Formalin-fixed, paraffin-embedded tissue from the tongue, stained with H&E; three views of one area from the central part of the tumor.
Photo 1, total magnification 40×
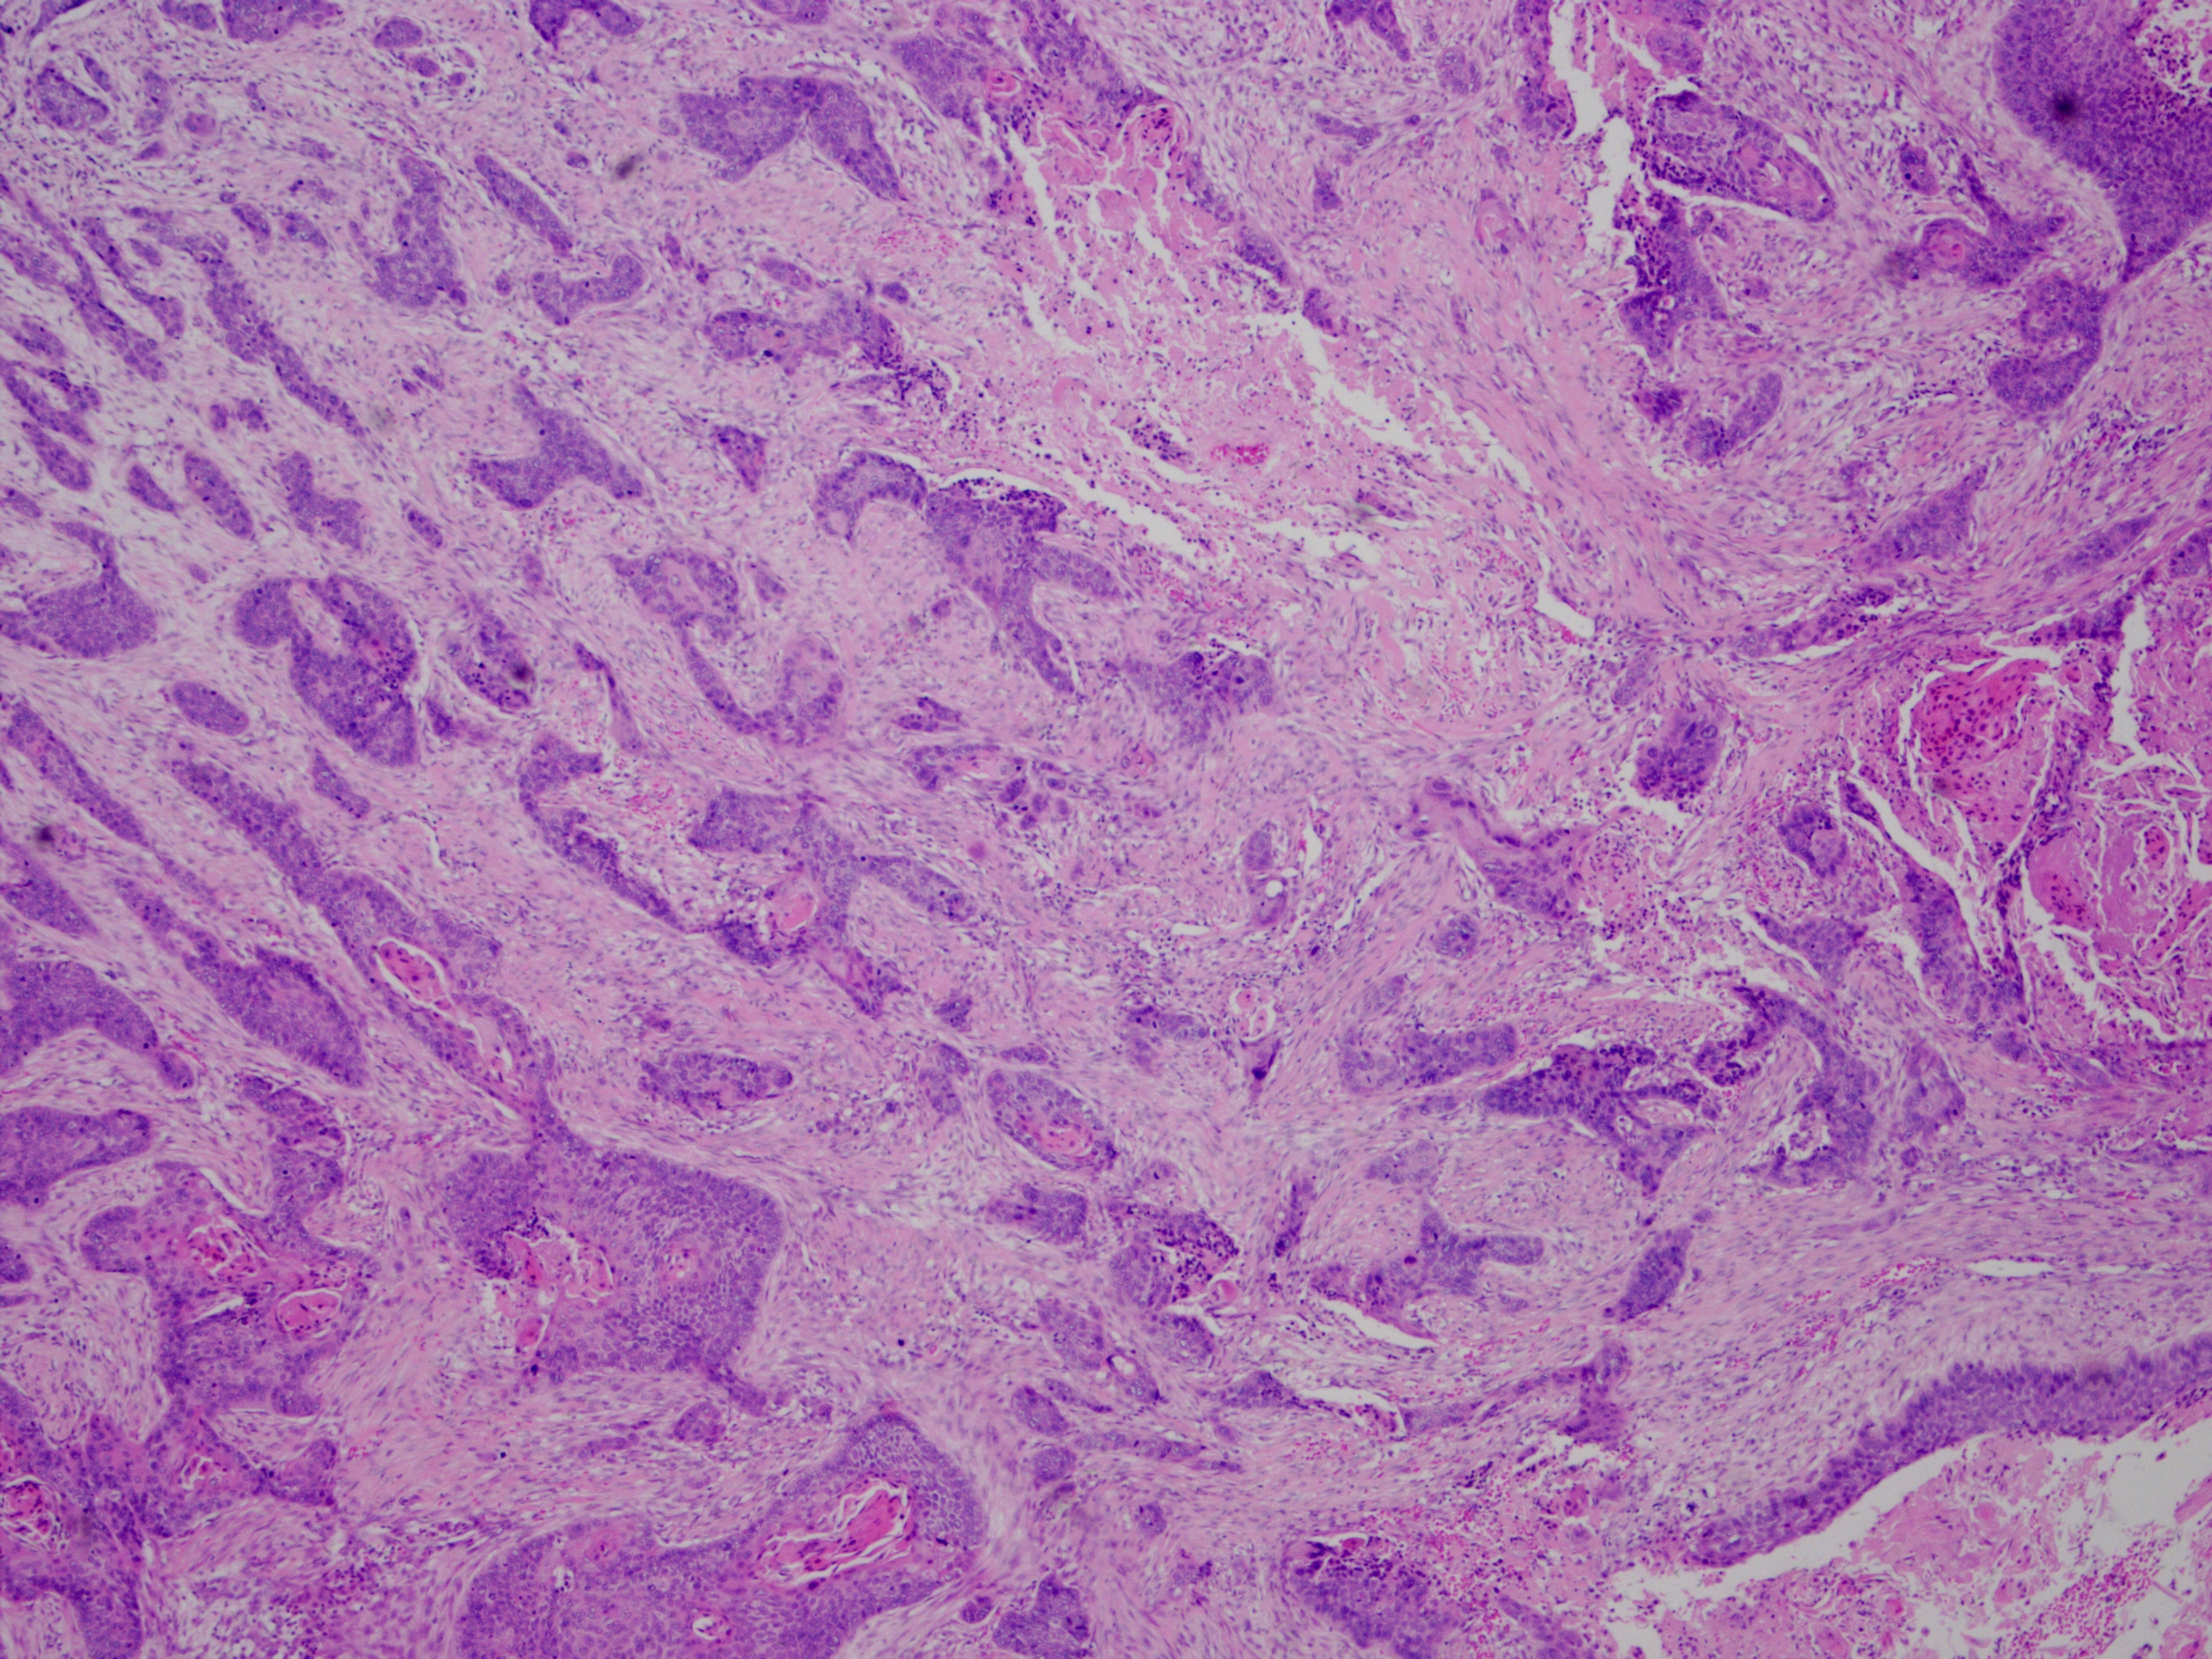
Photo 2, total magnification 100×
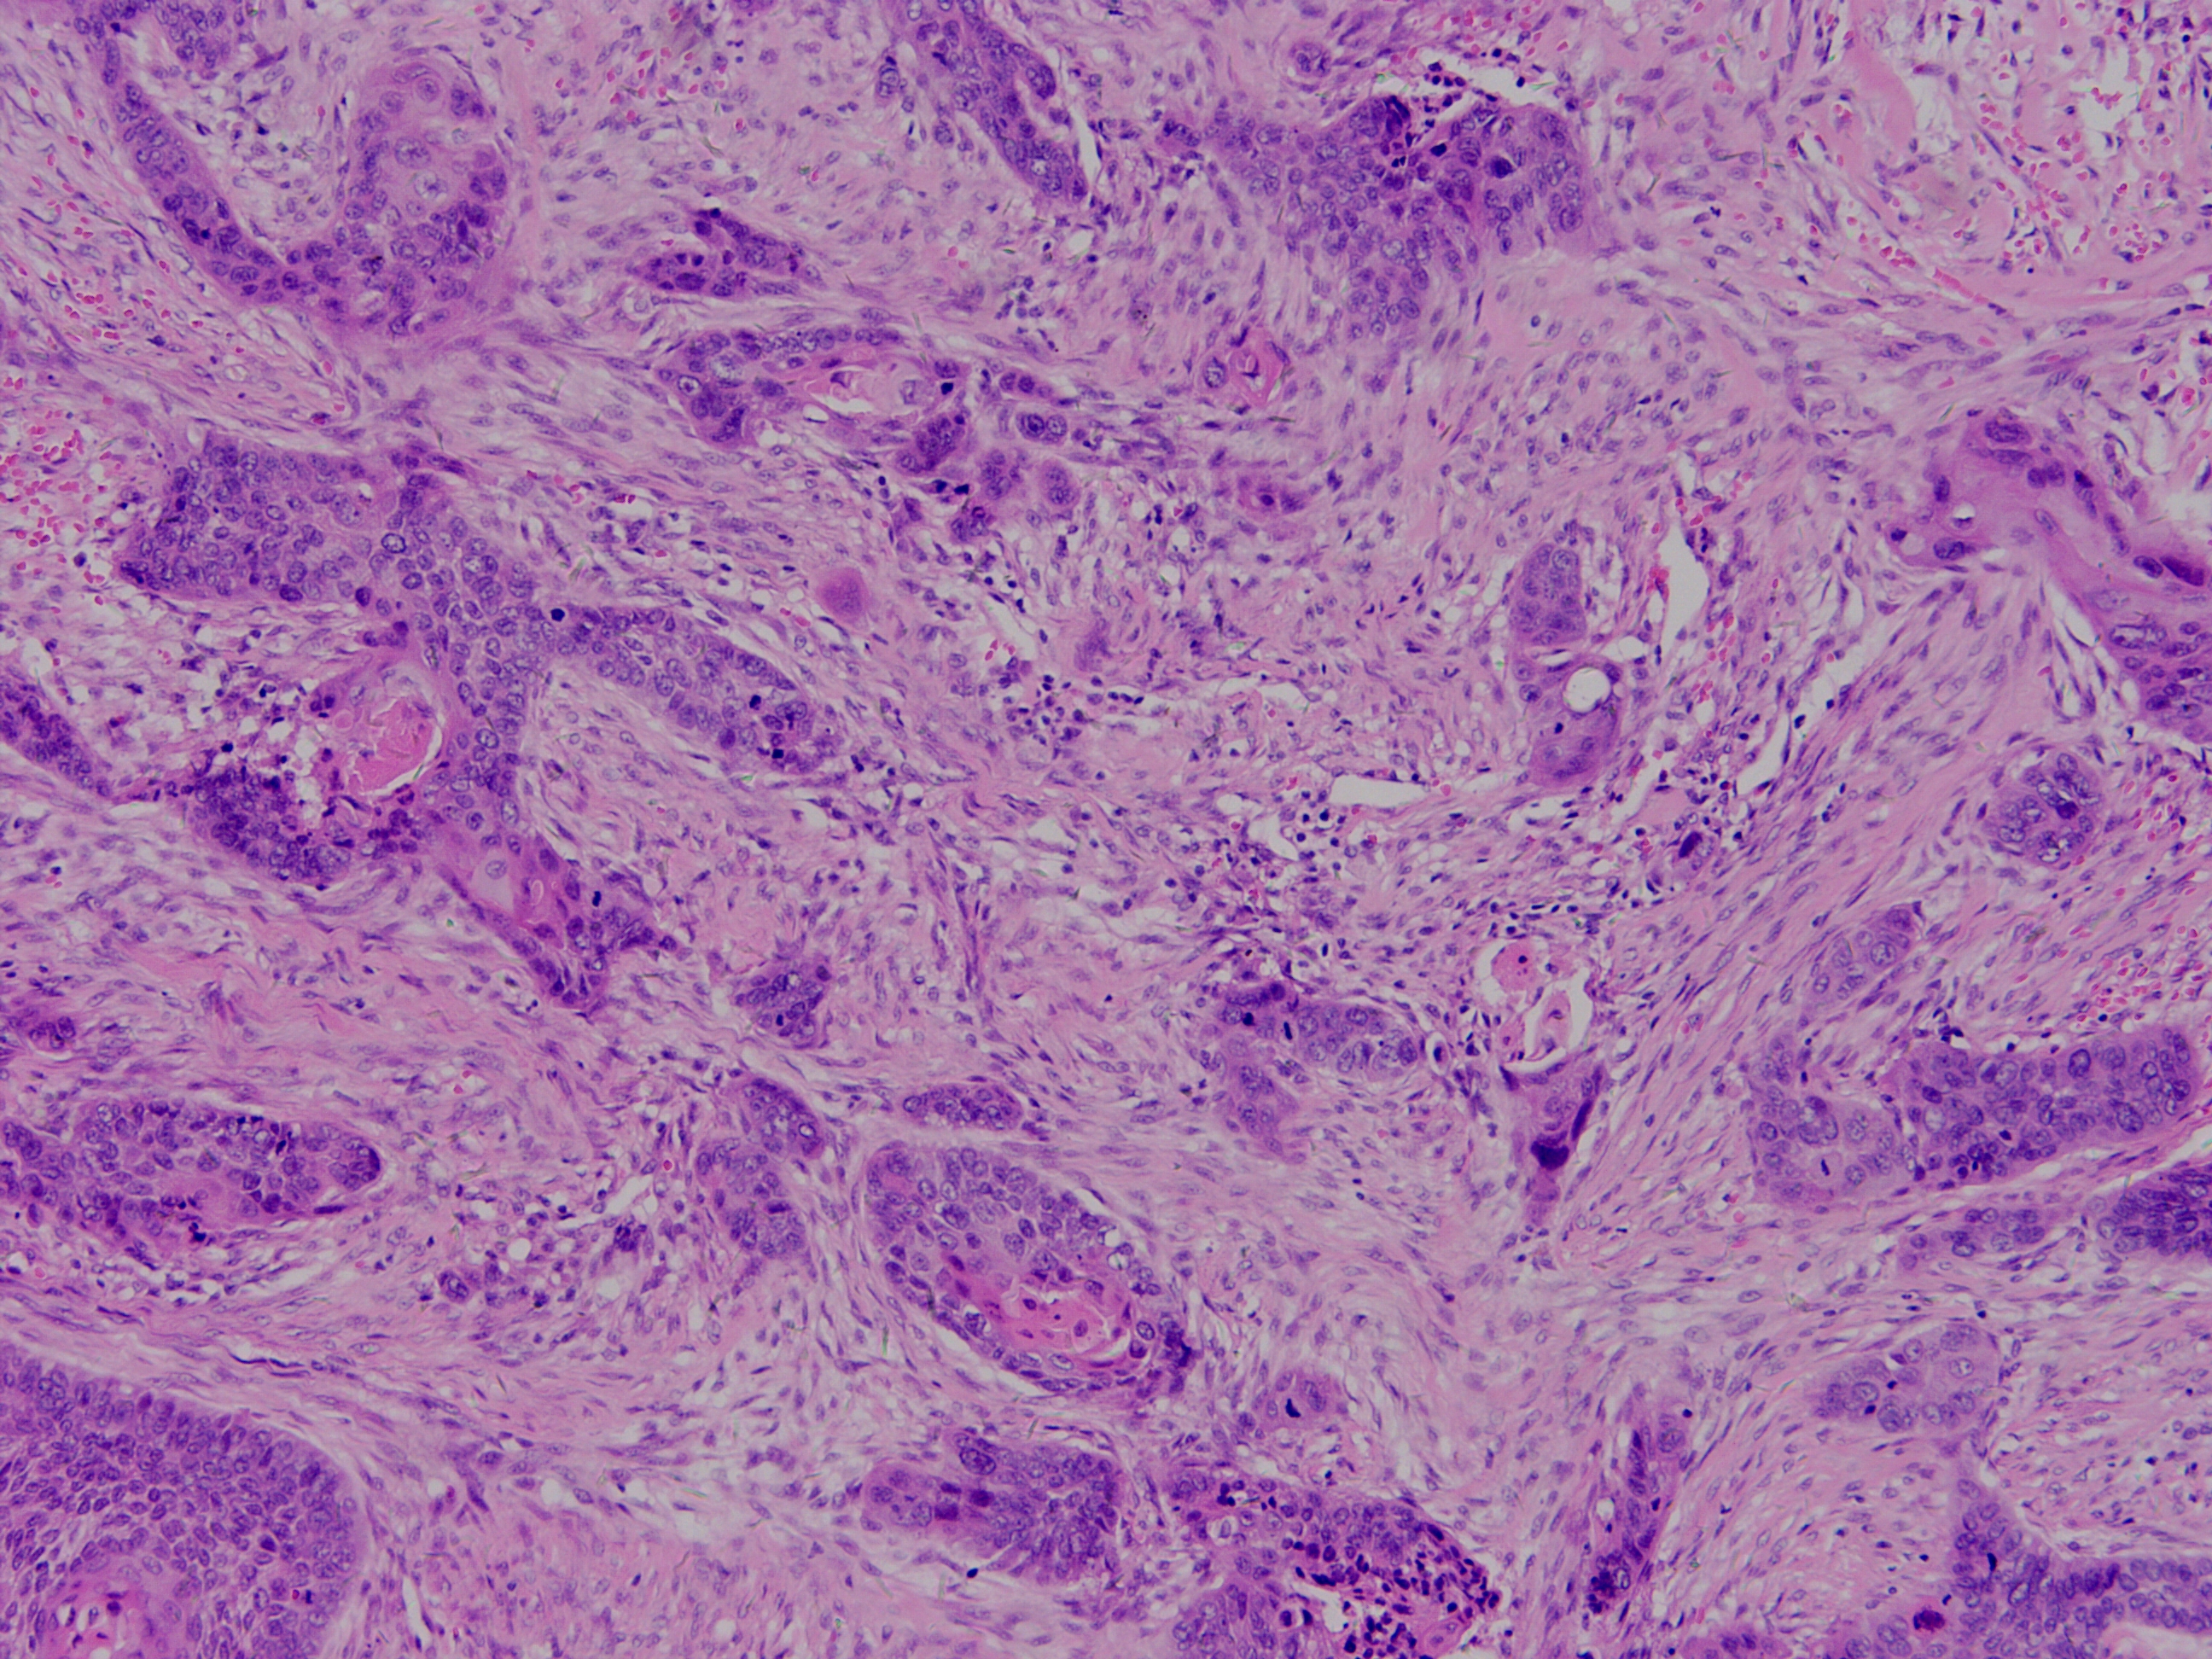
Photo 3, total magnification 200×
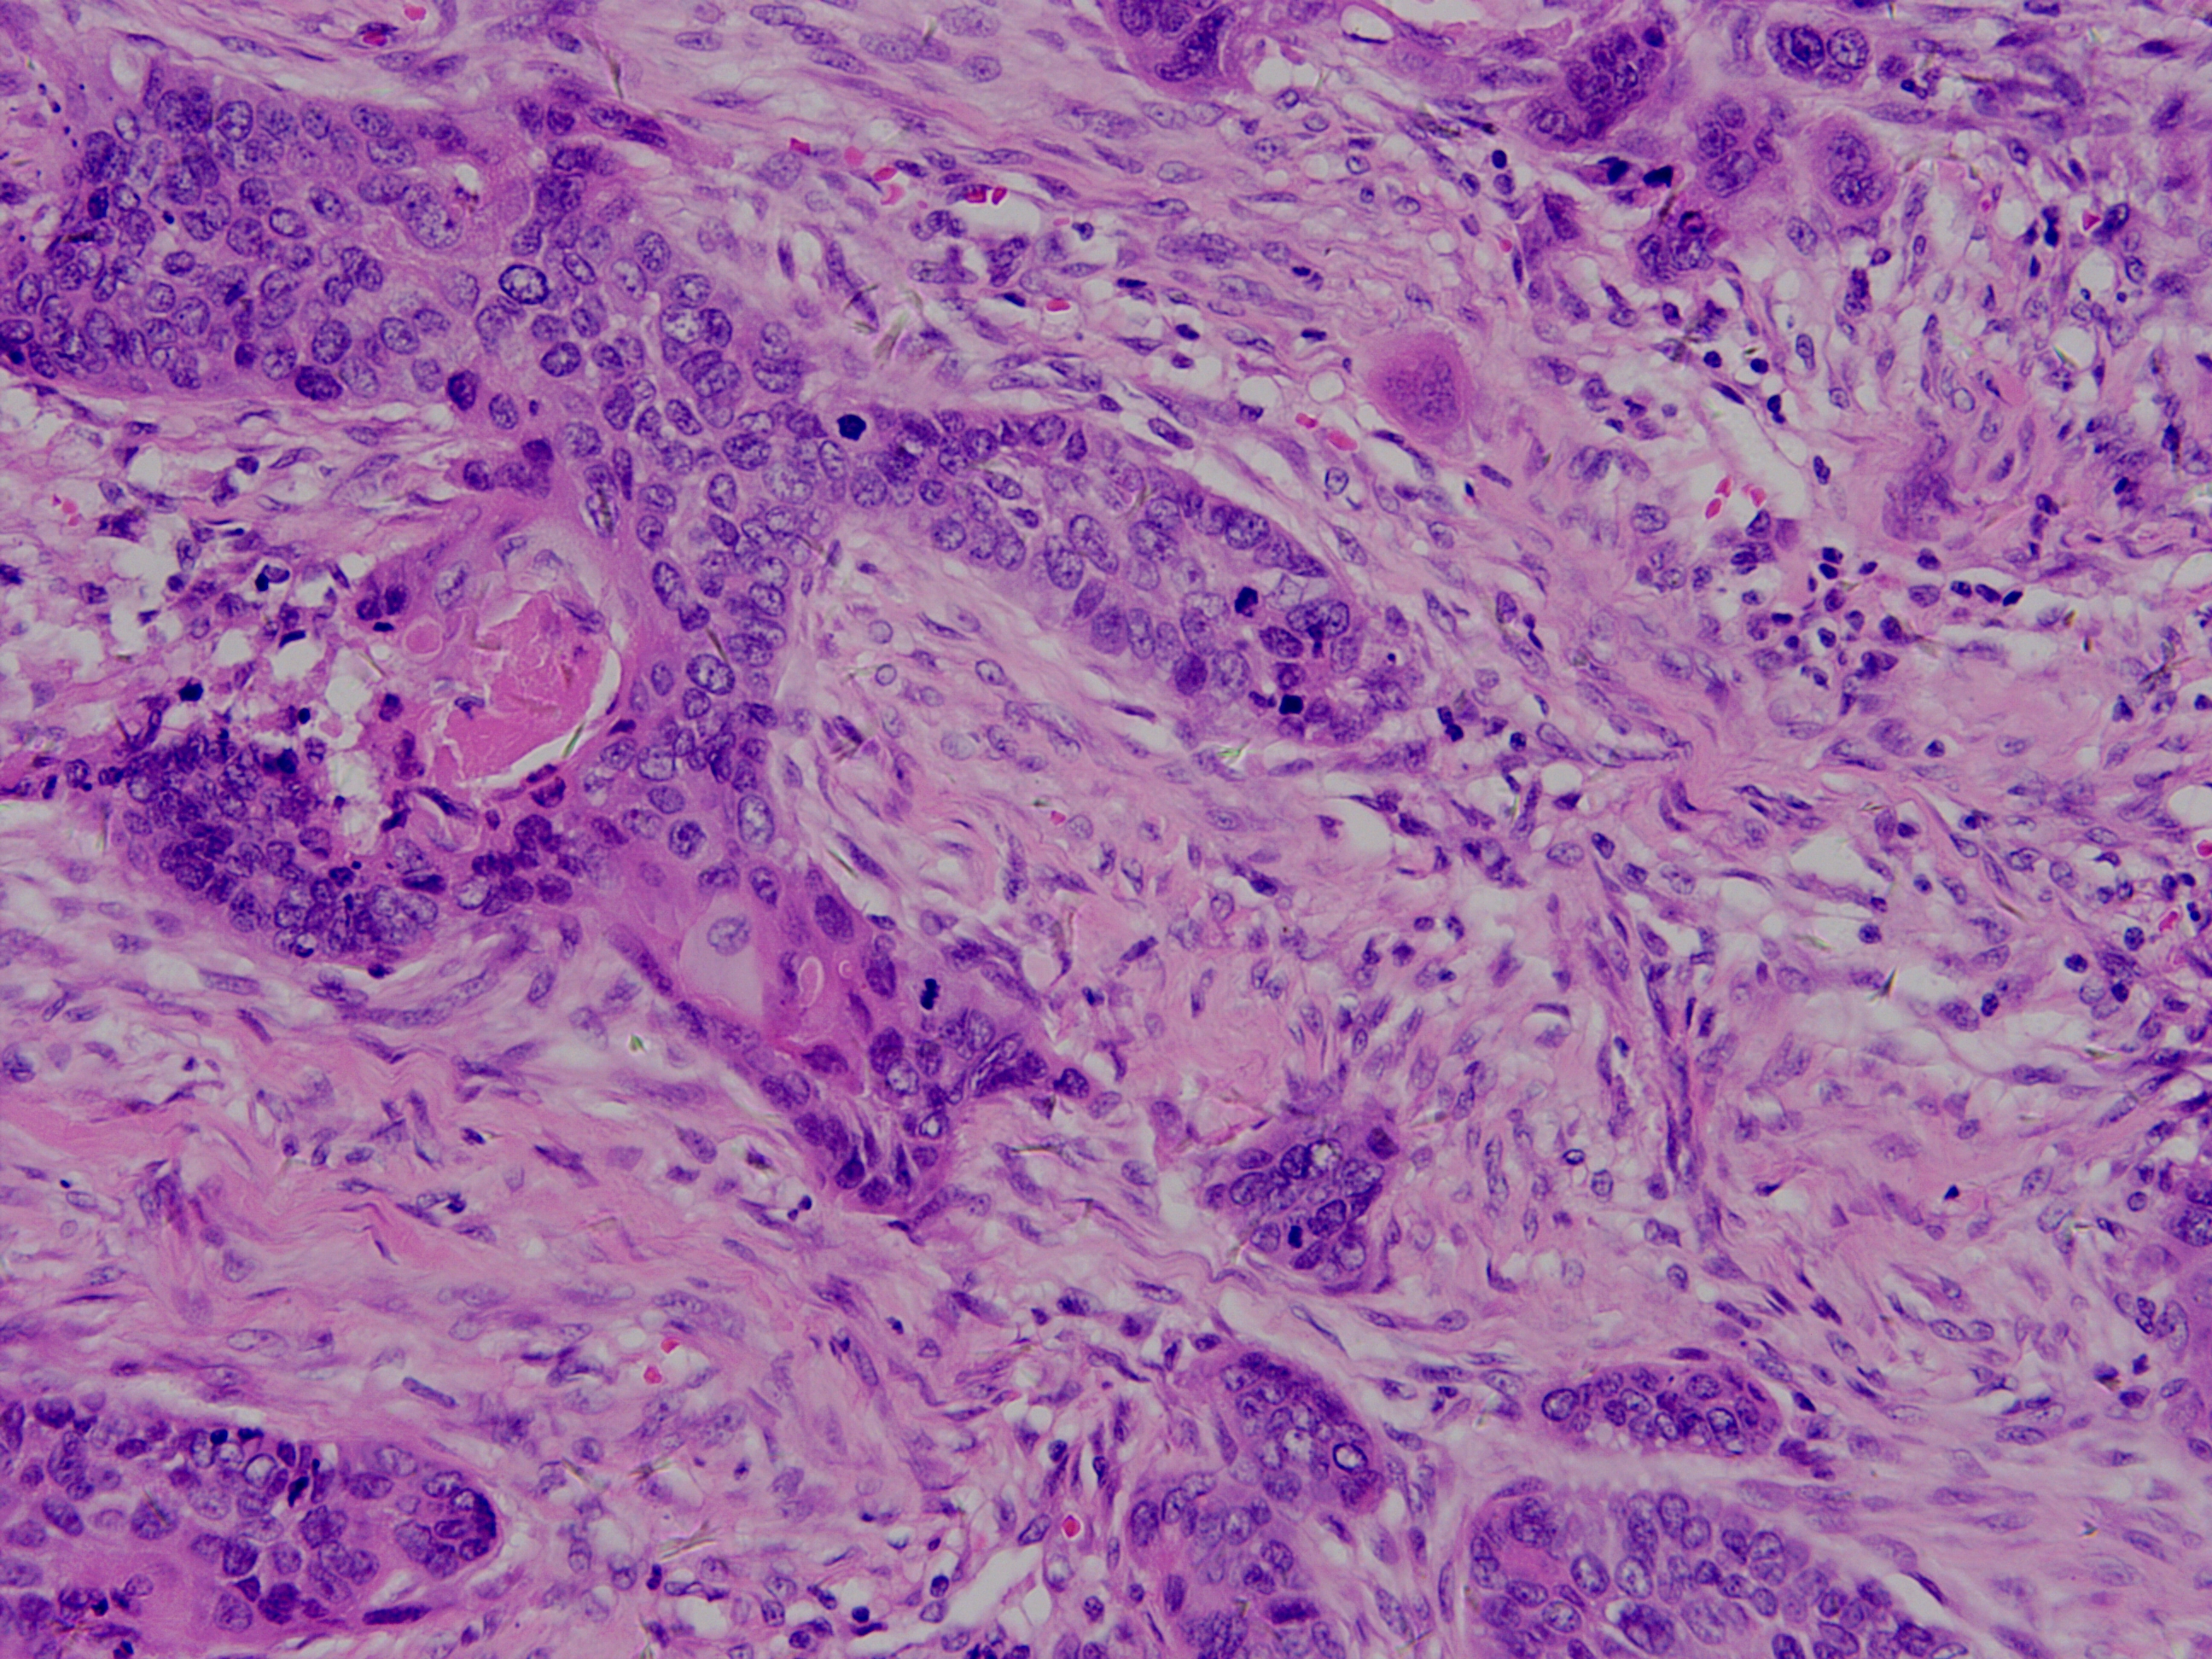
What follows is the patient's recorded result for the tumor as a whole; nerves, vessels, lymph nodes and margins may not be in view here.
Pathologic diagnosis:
Oral squamous cell carcinoma, well differentiated.
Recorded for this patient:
The record also documents perineural invasion and metastasis to head and neck lymph nodes. The record shows no intravascular tumor emboli. The surgical margin was recorded as negative.